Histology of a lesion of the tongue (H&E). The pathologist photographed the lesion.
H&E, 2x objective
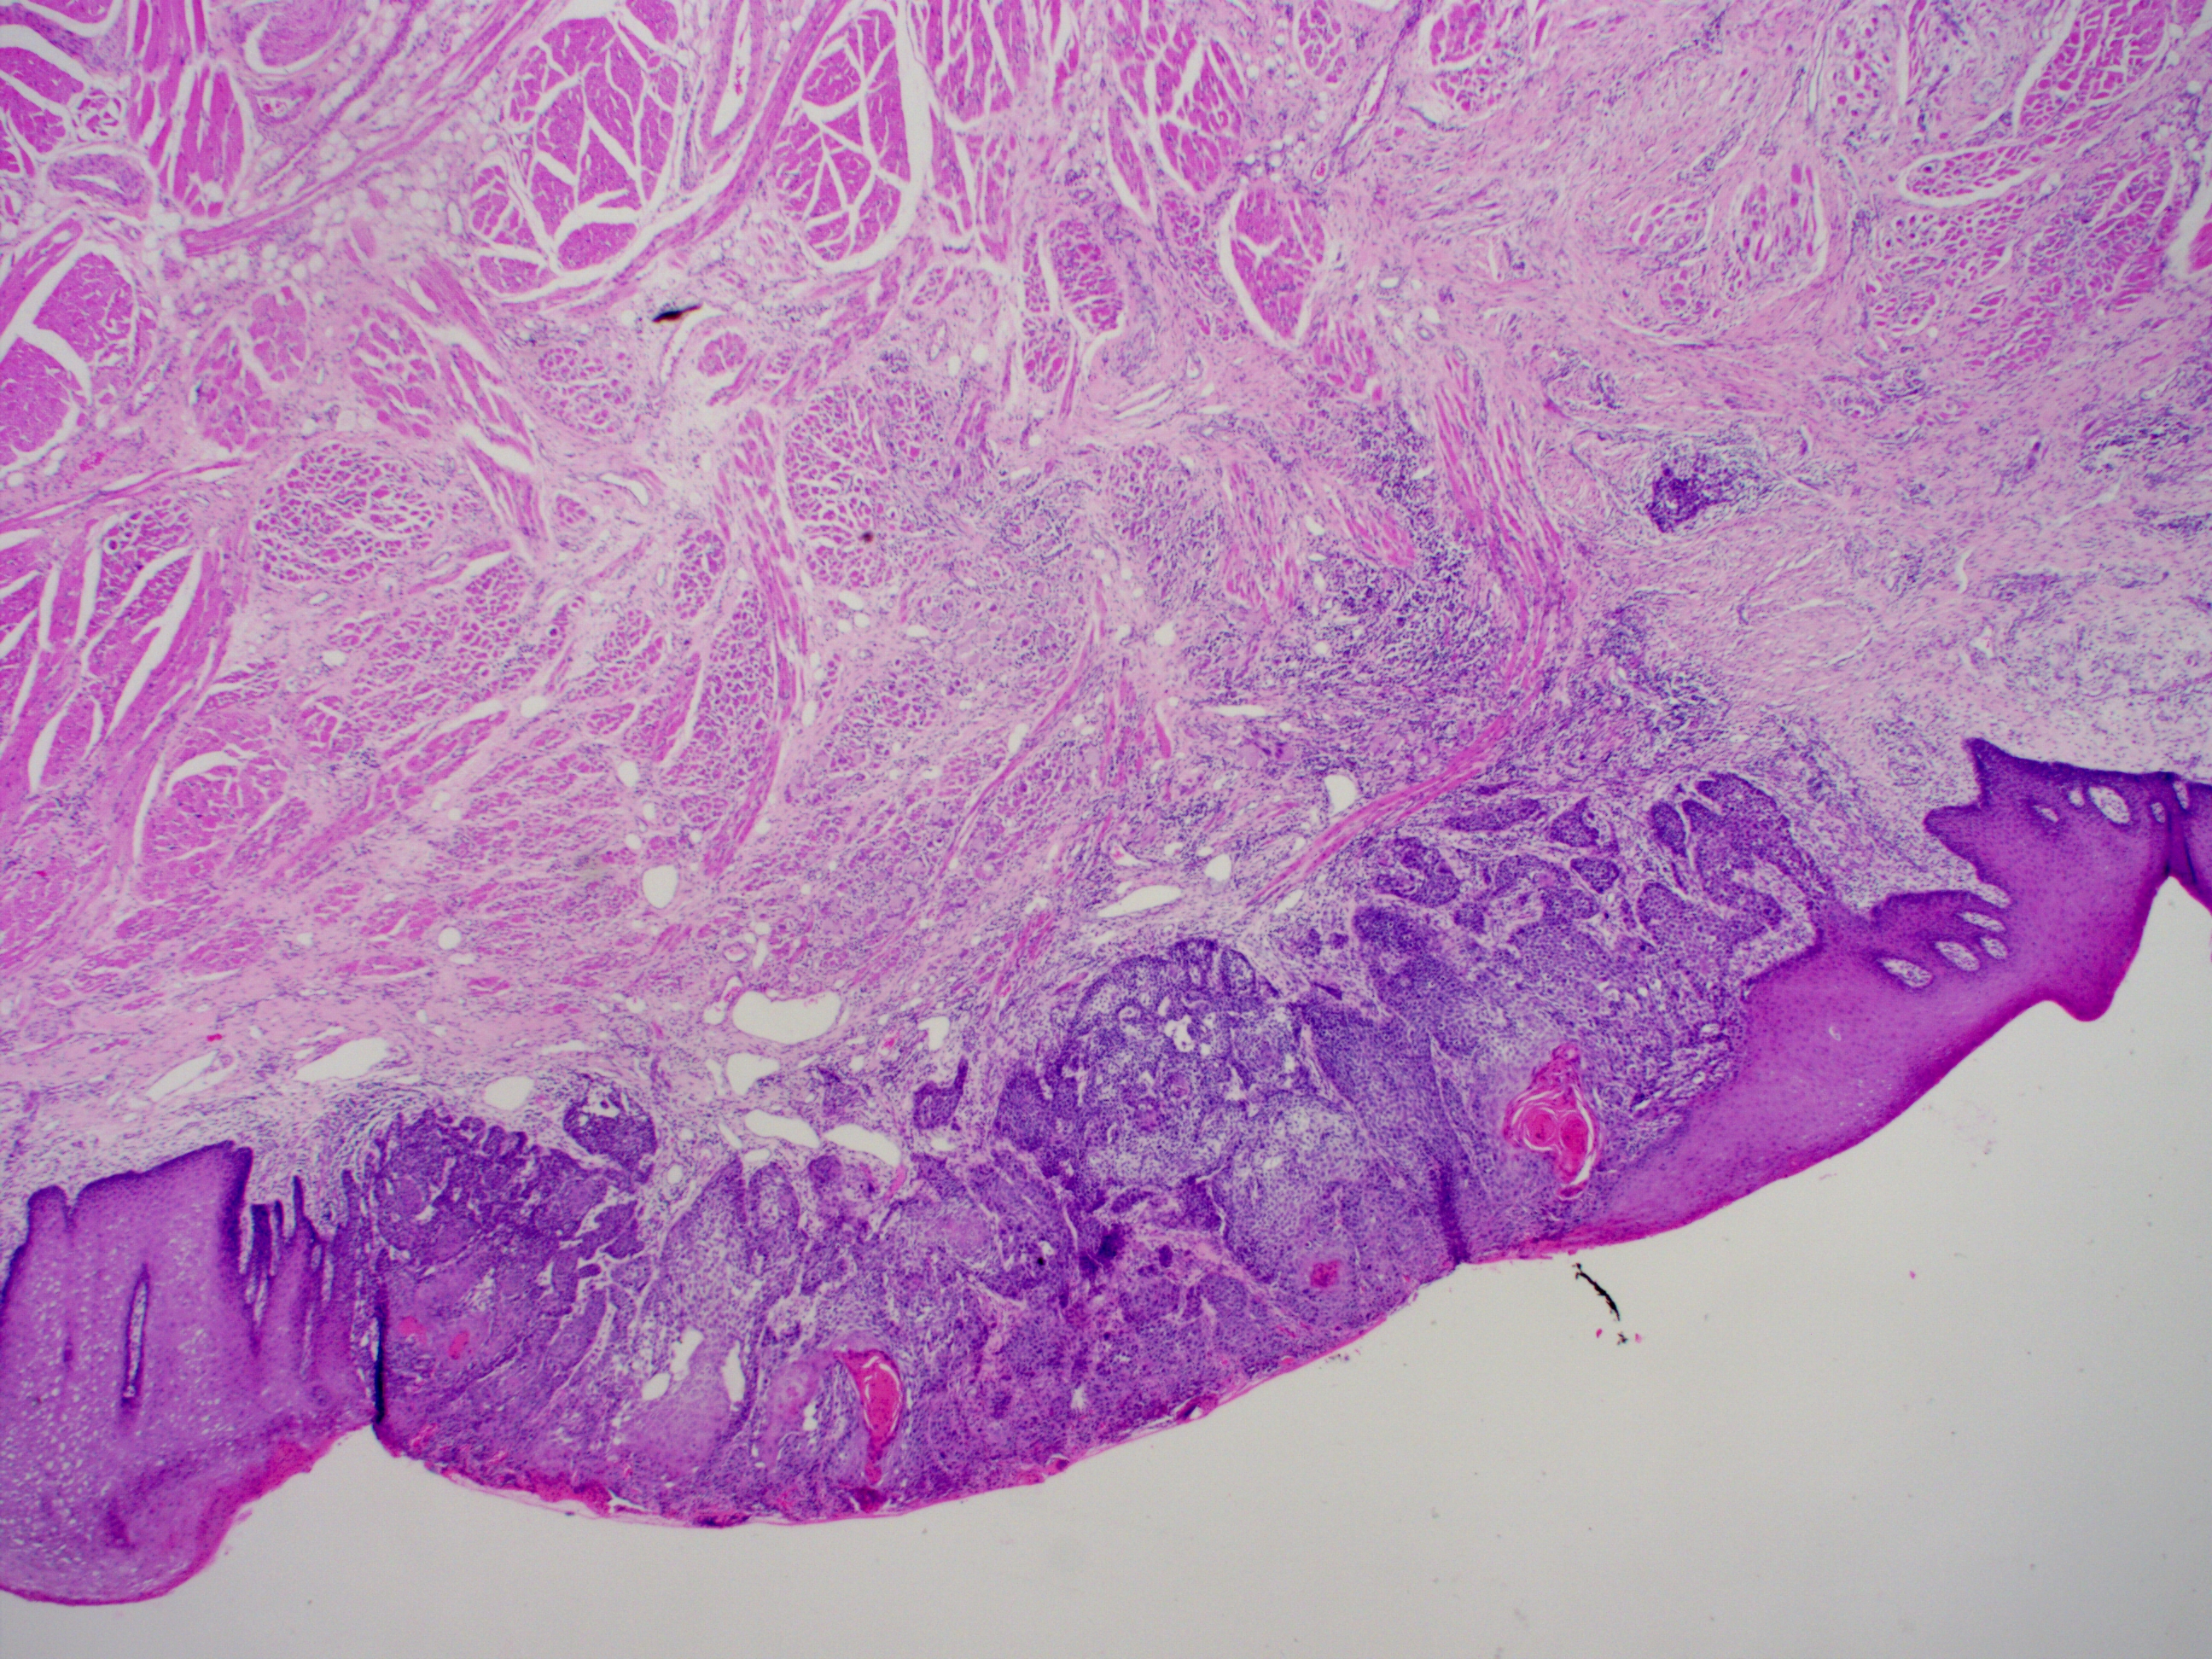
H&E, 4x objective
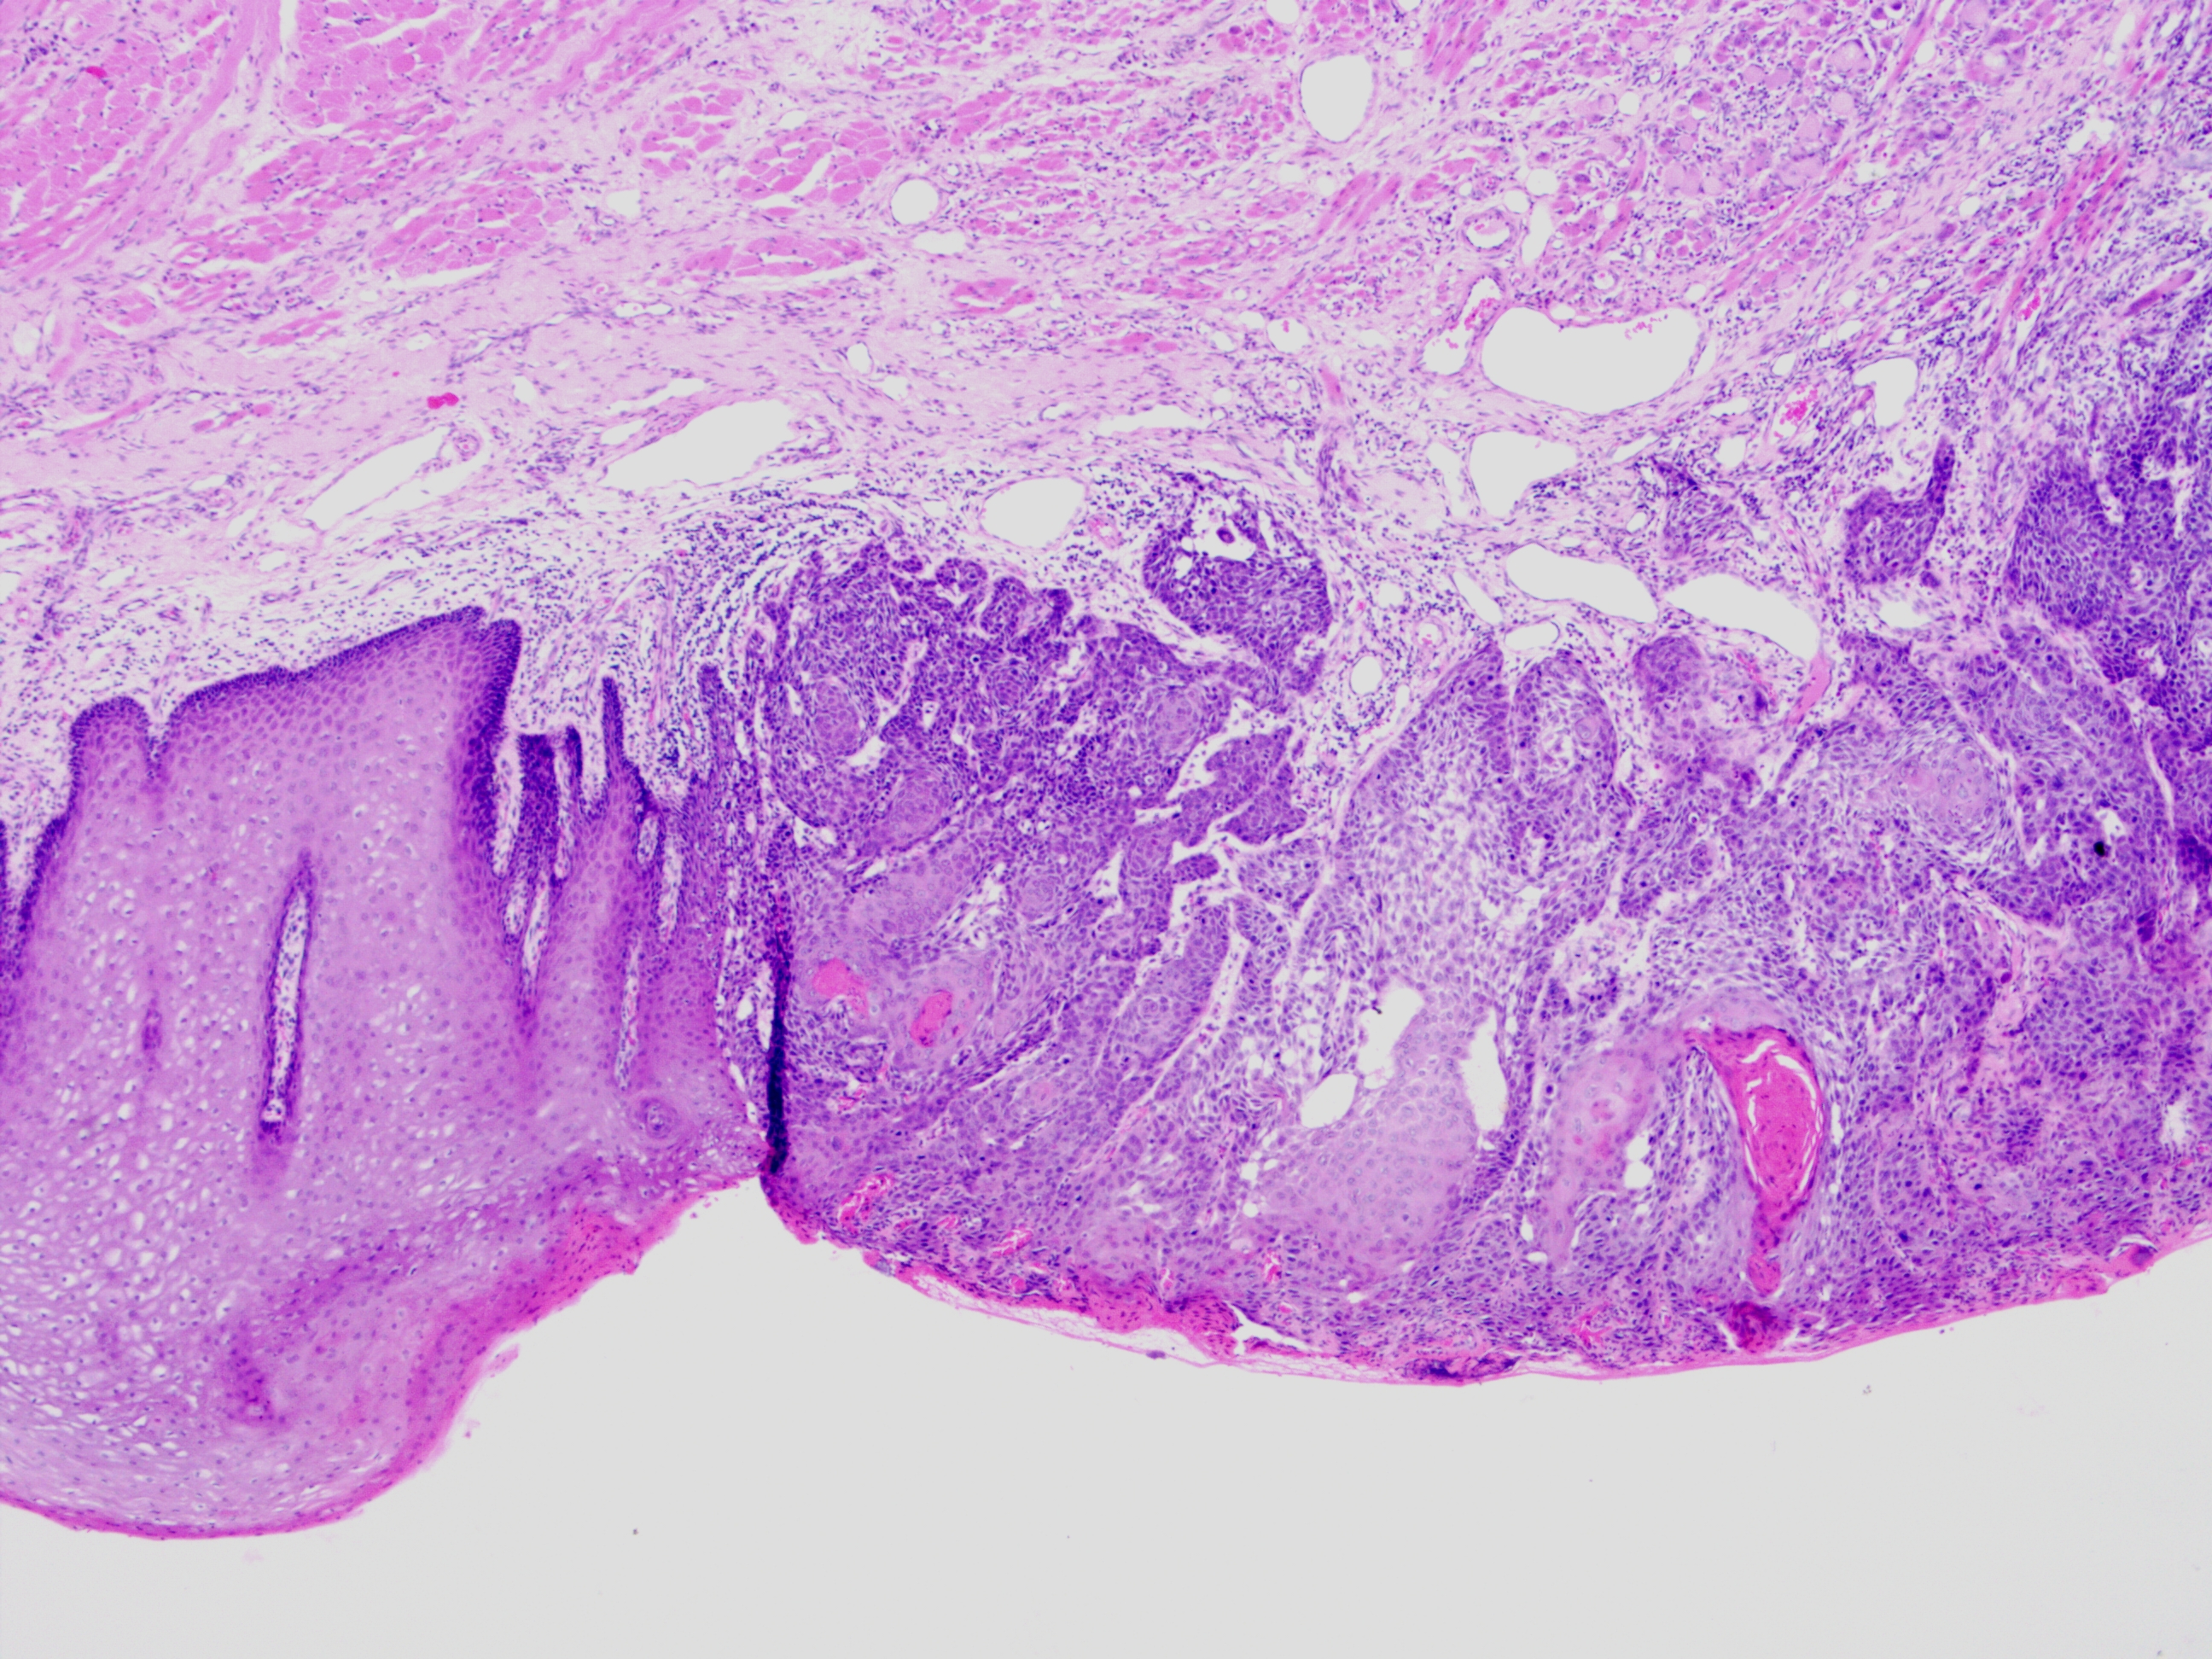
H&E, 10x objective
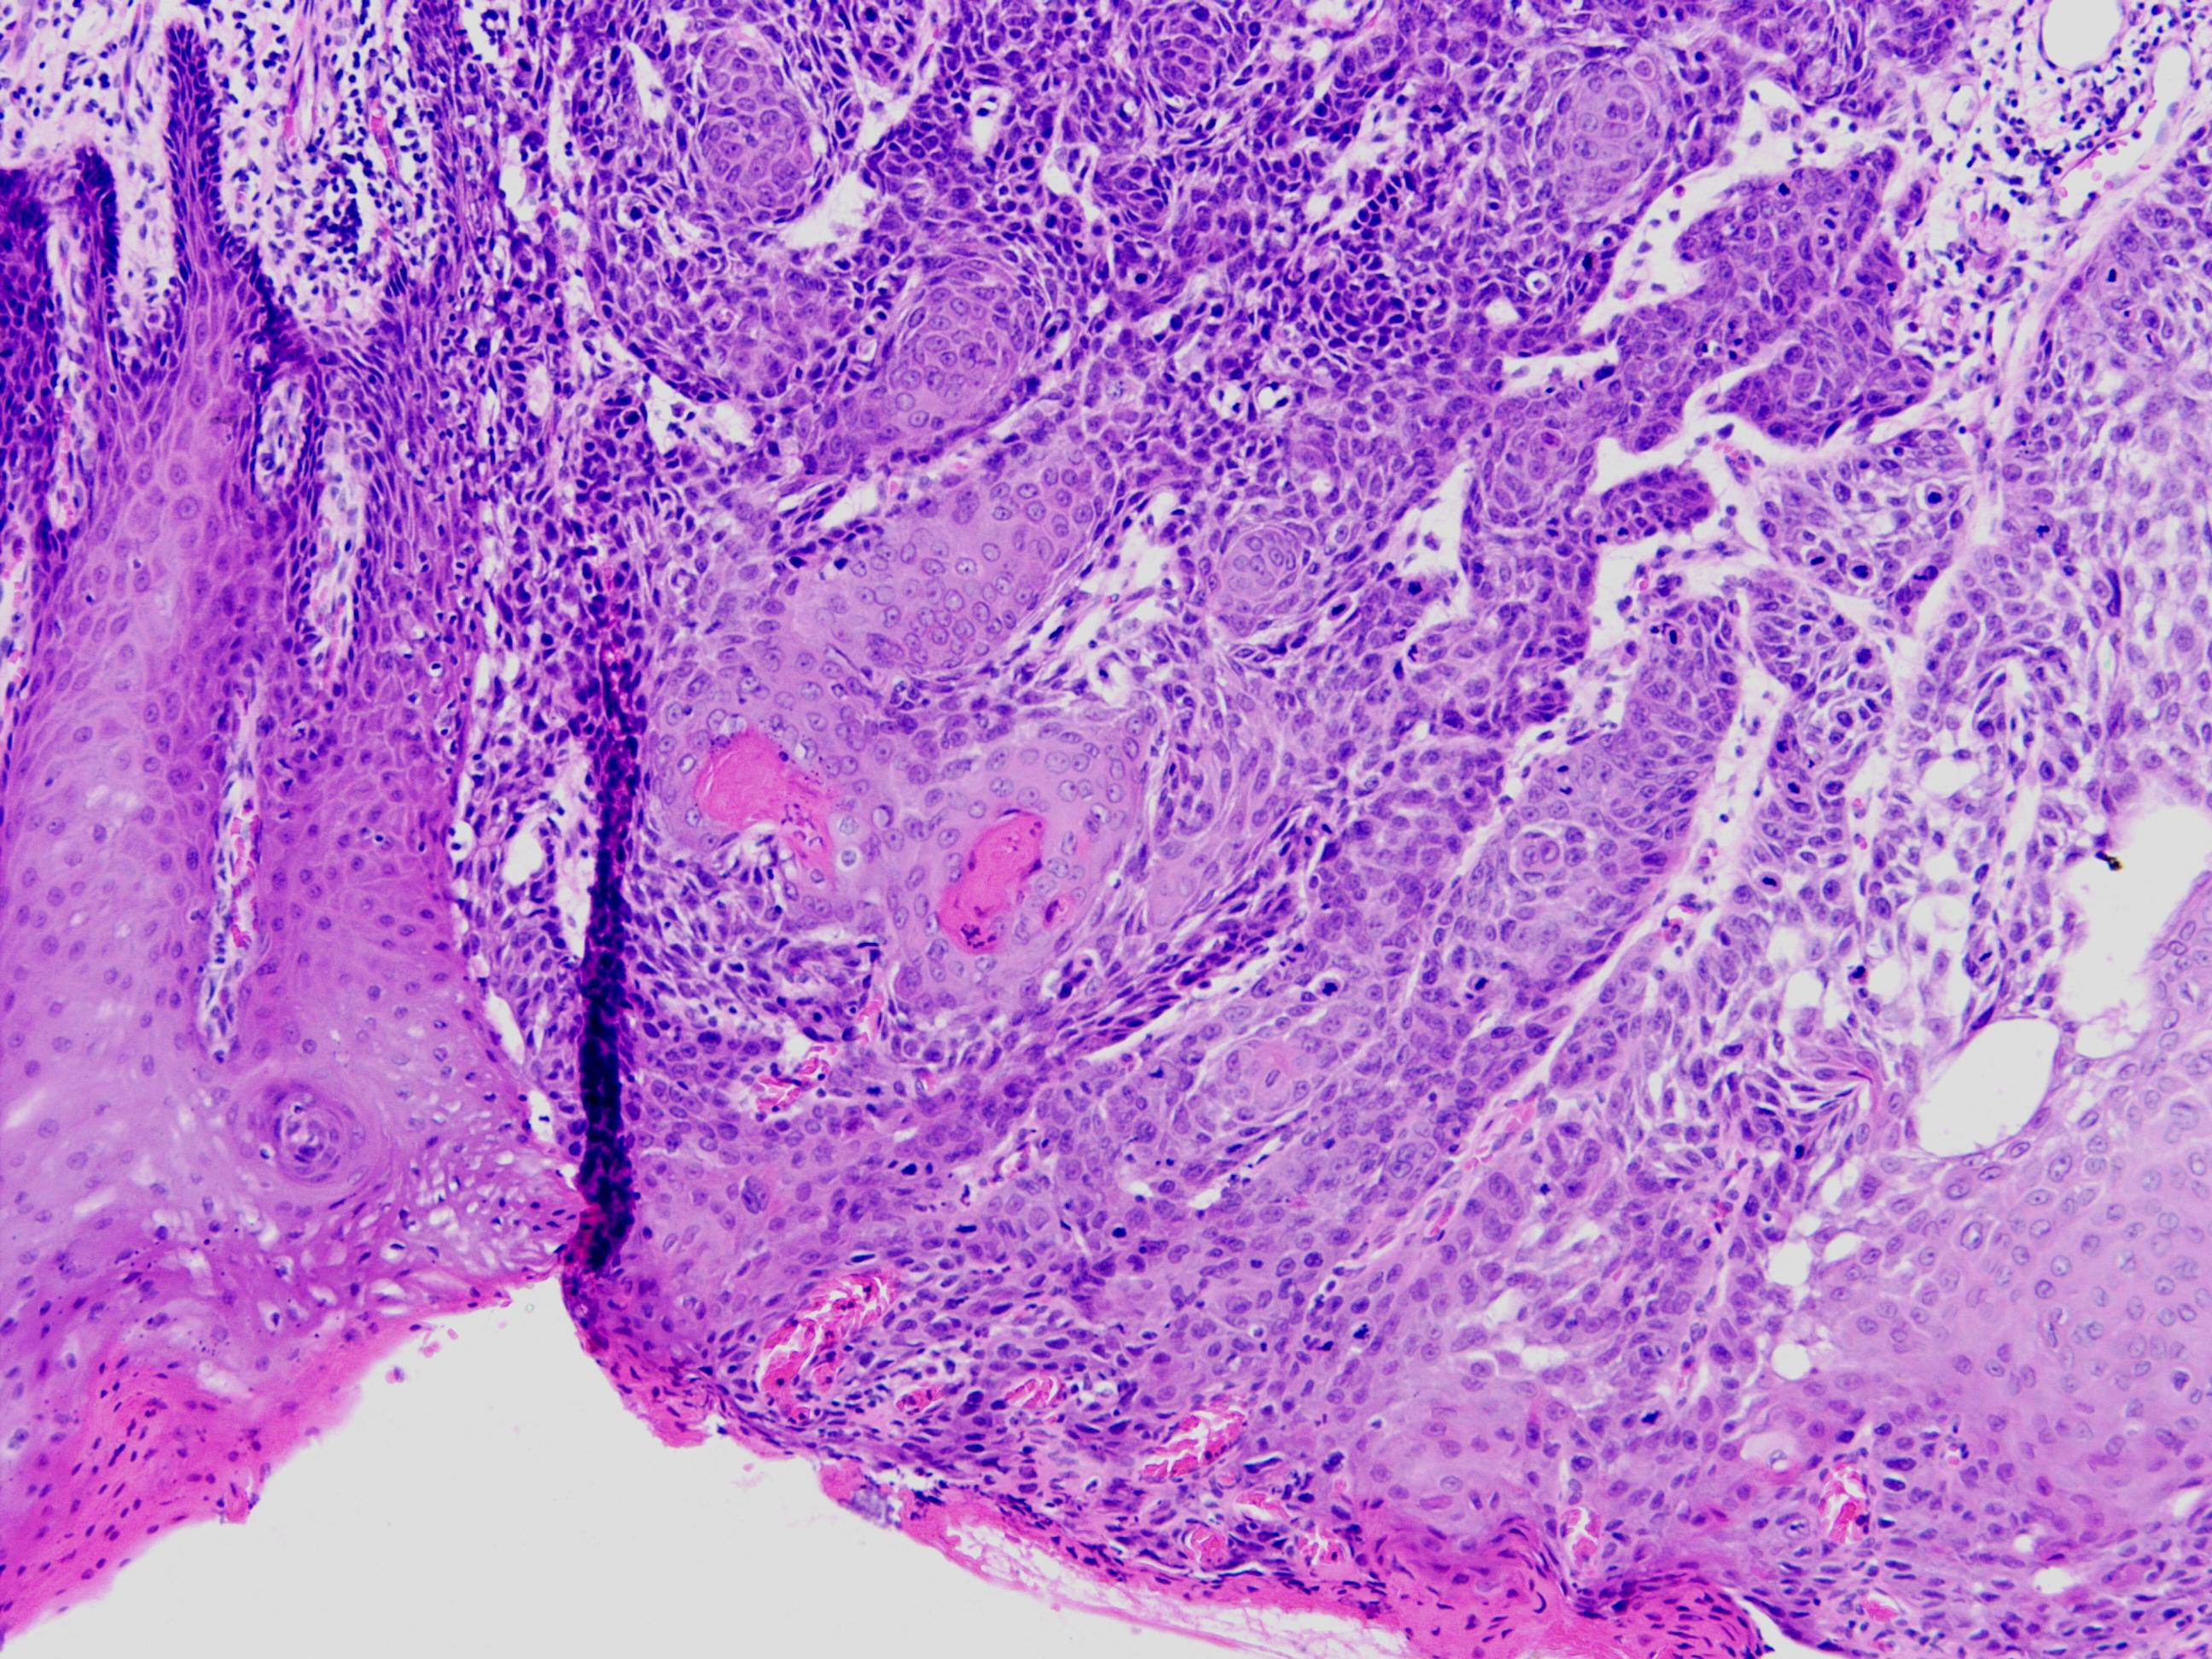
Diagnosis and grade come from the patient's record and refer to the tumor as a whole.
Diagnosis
Moderately differentiated squamous cell carcinoma (G2).